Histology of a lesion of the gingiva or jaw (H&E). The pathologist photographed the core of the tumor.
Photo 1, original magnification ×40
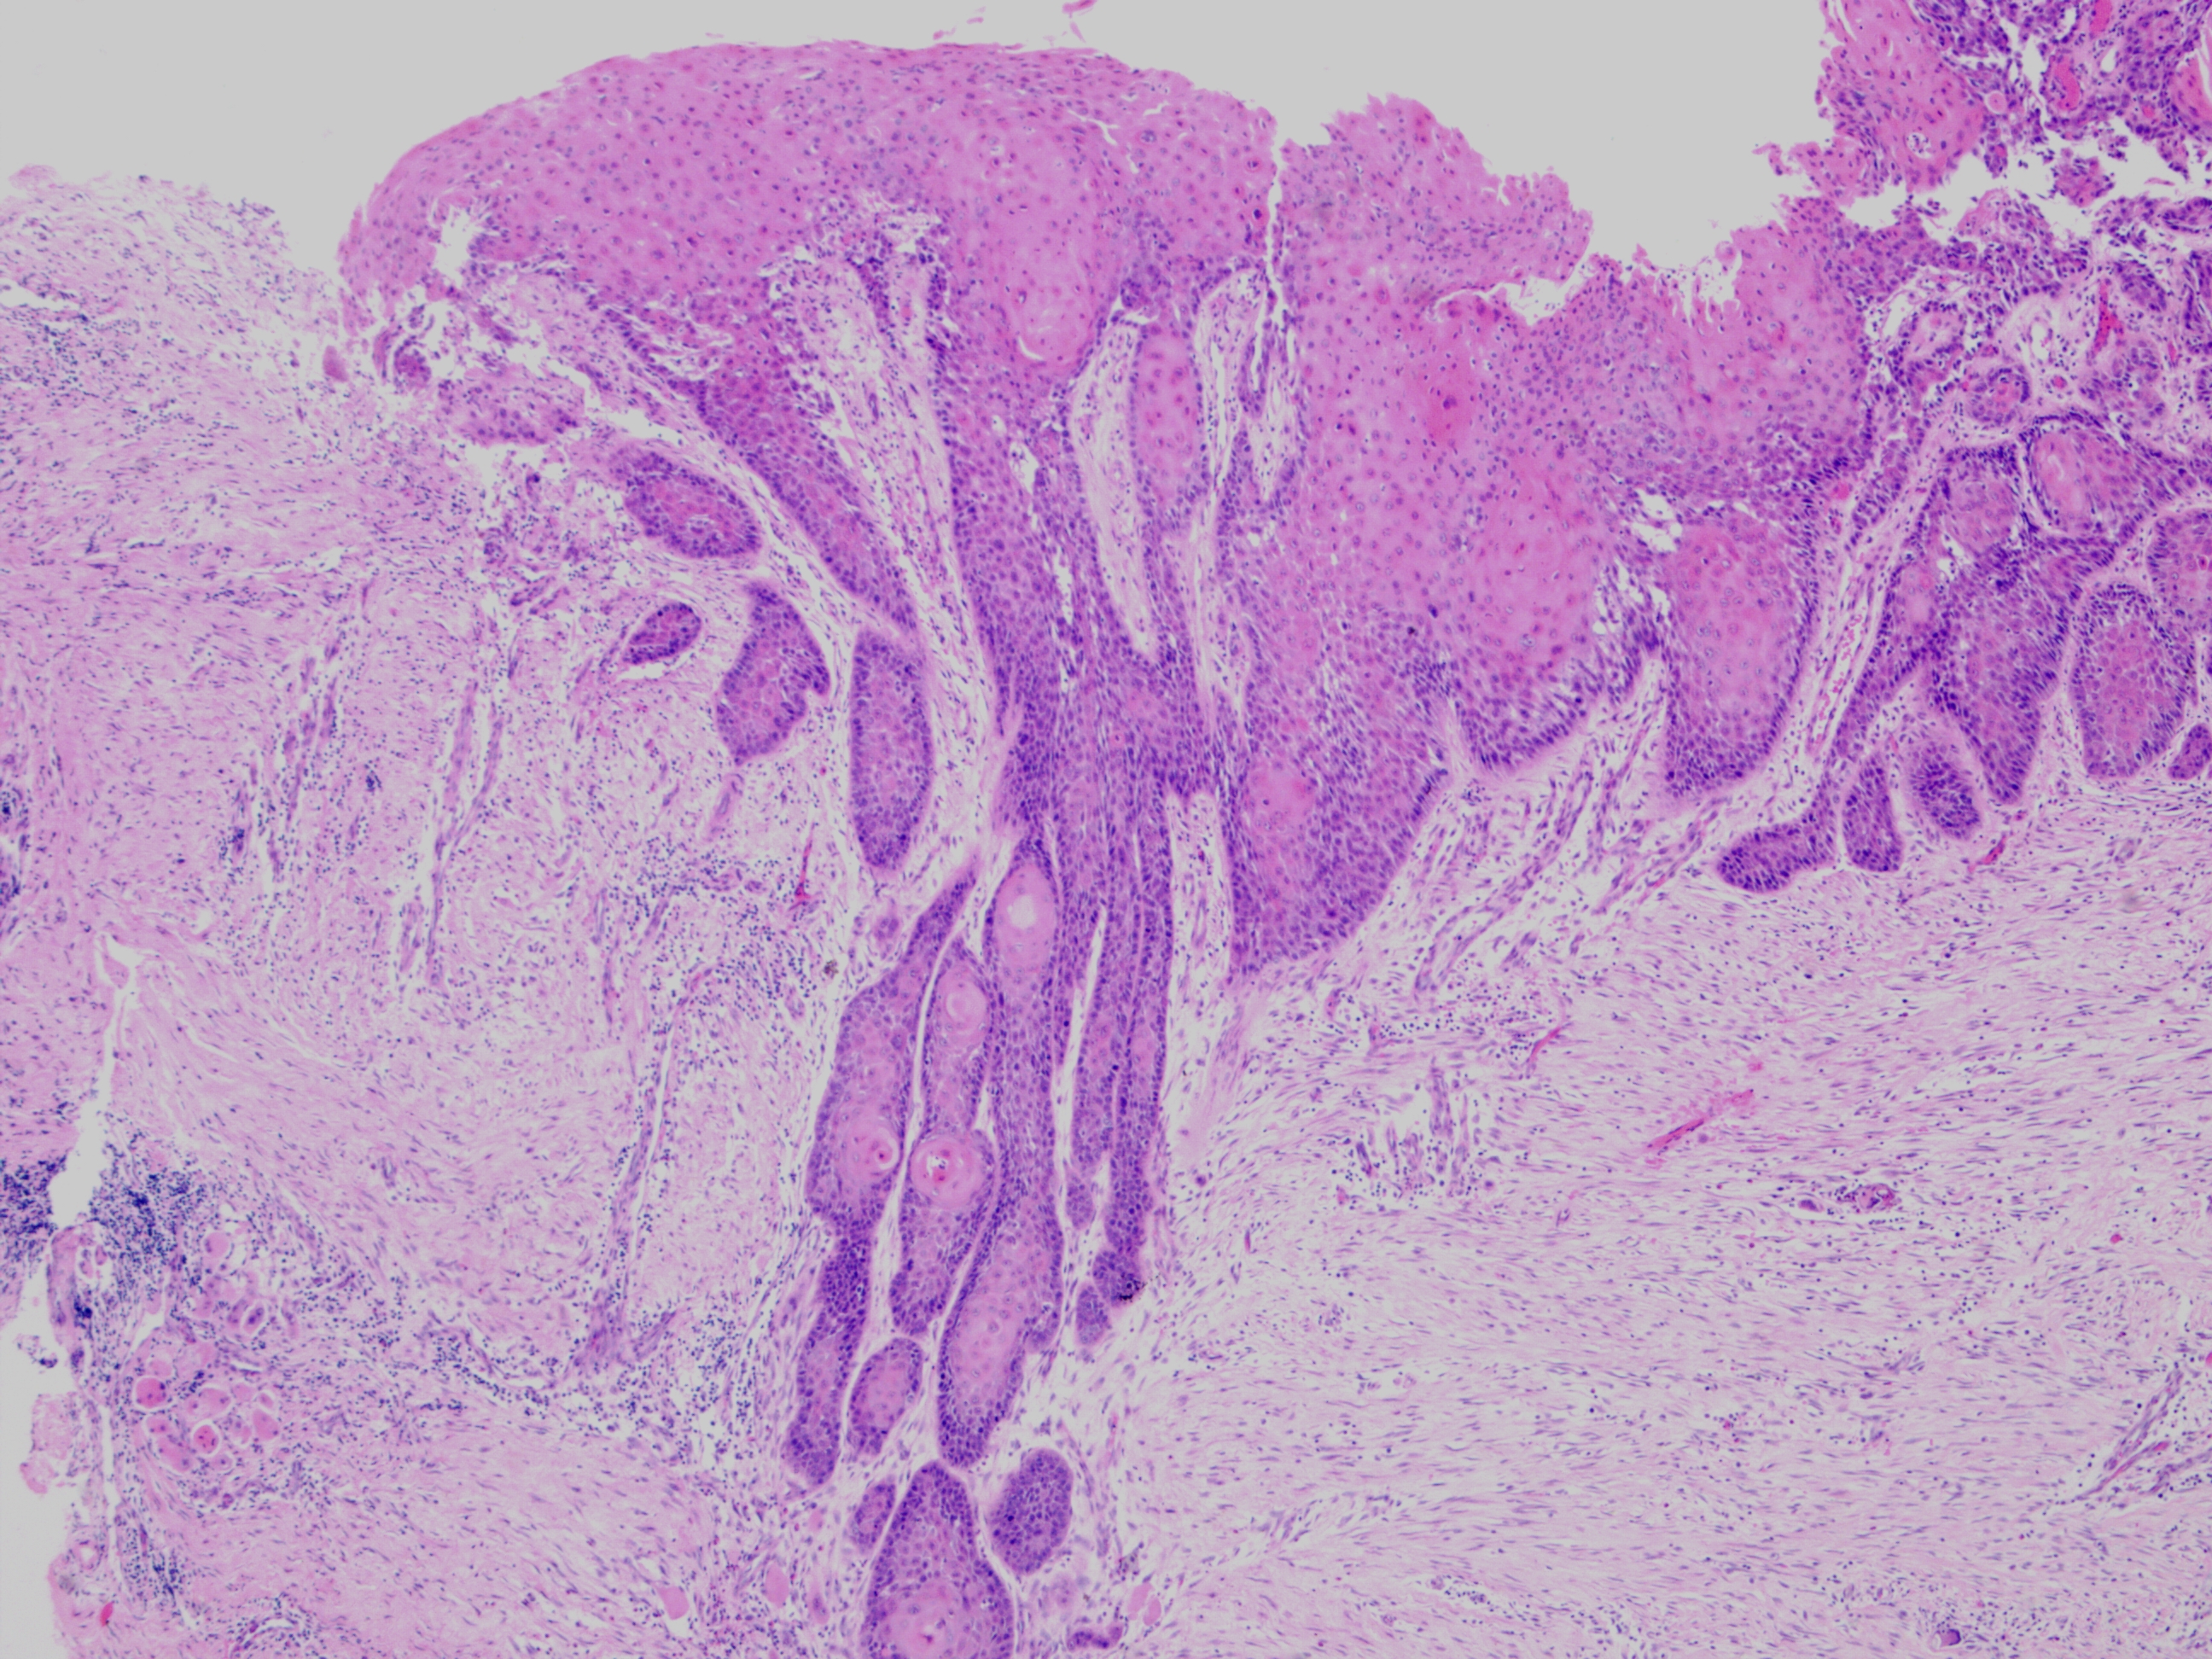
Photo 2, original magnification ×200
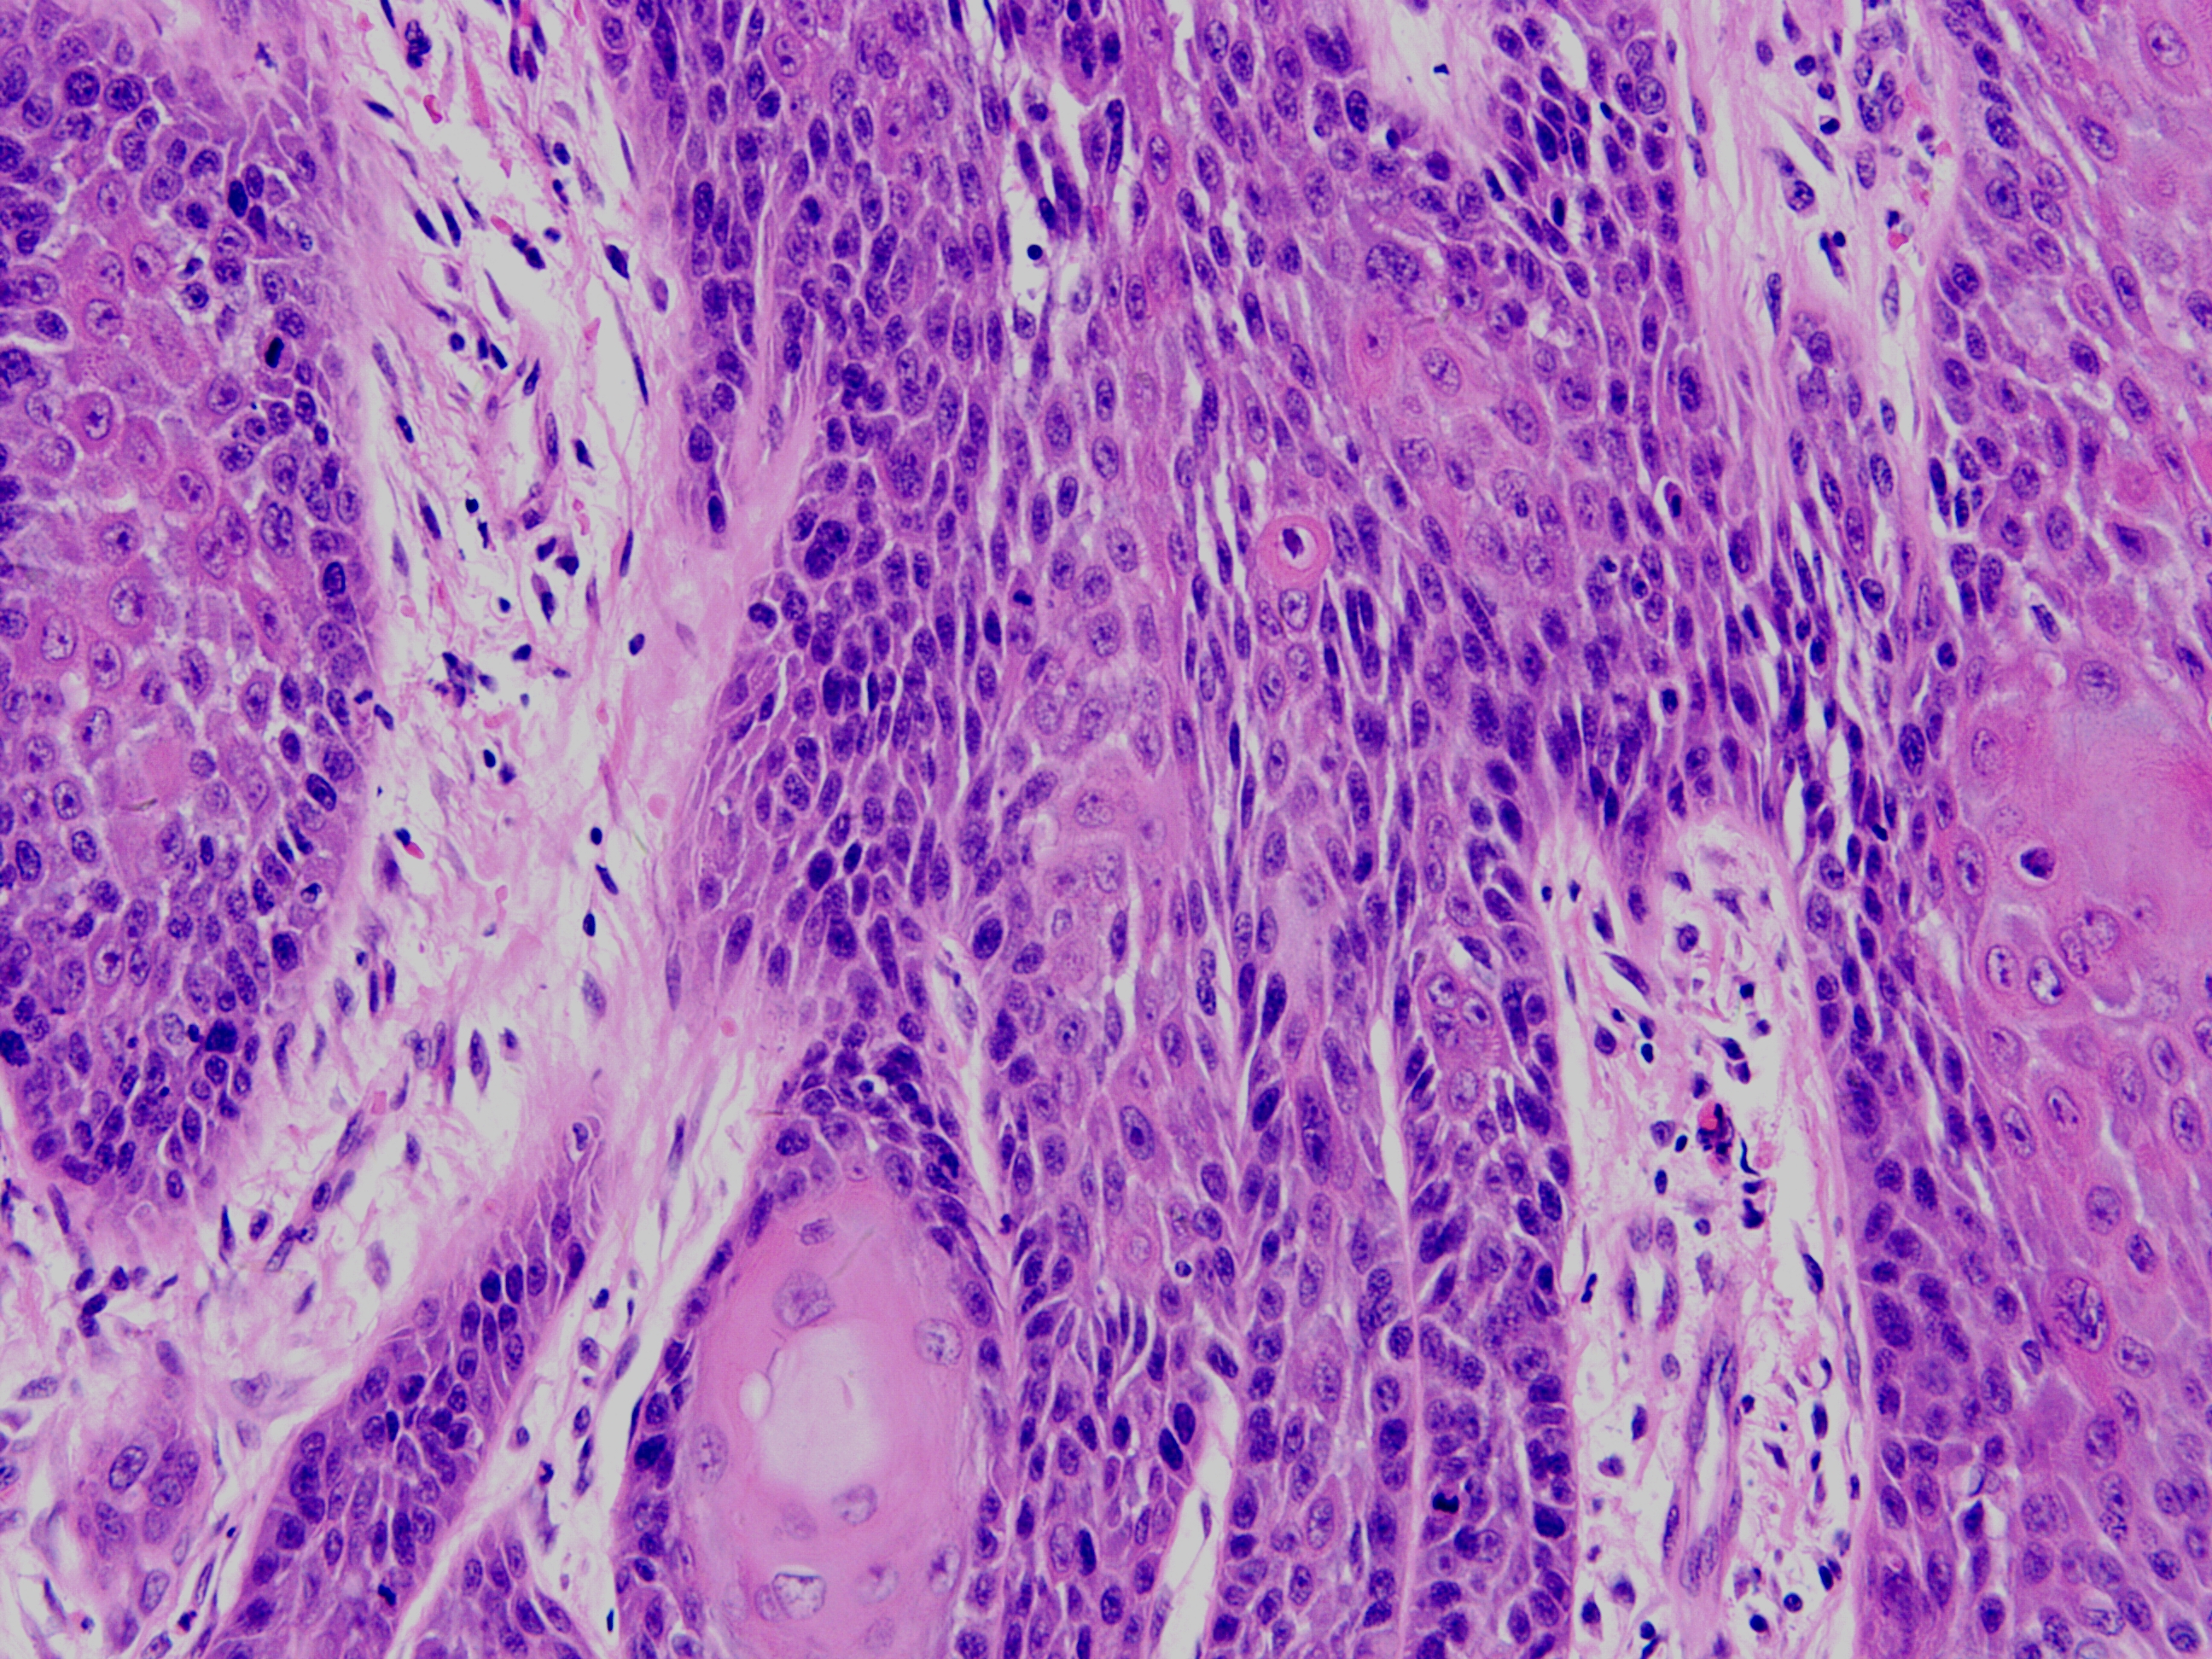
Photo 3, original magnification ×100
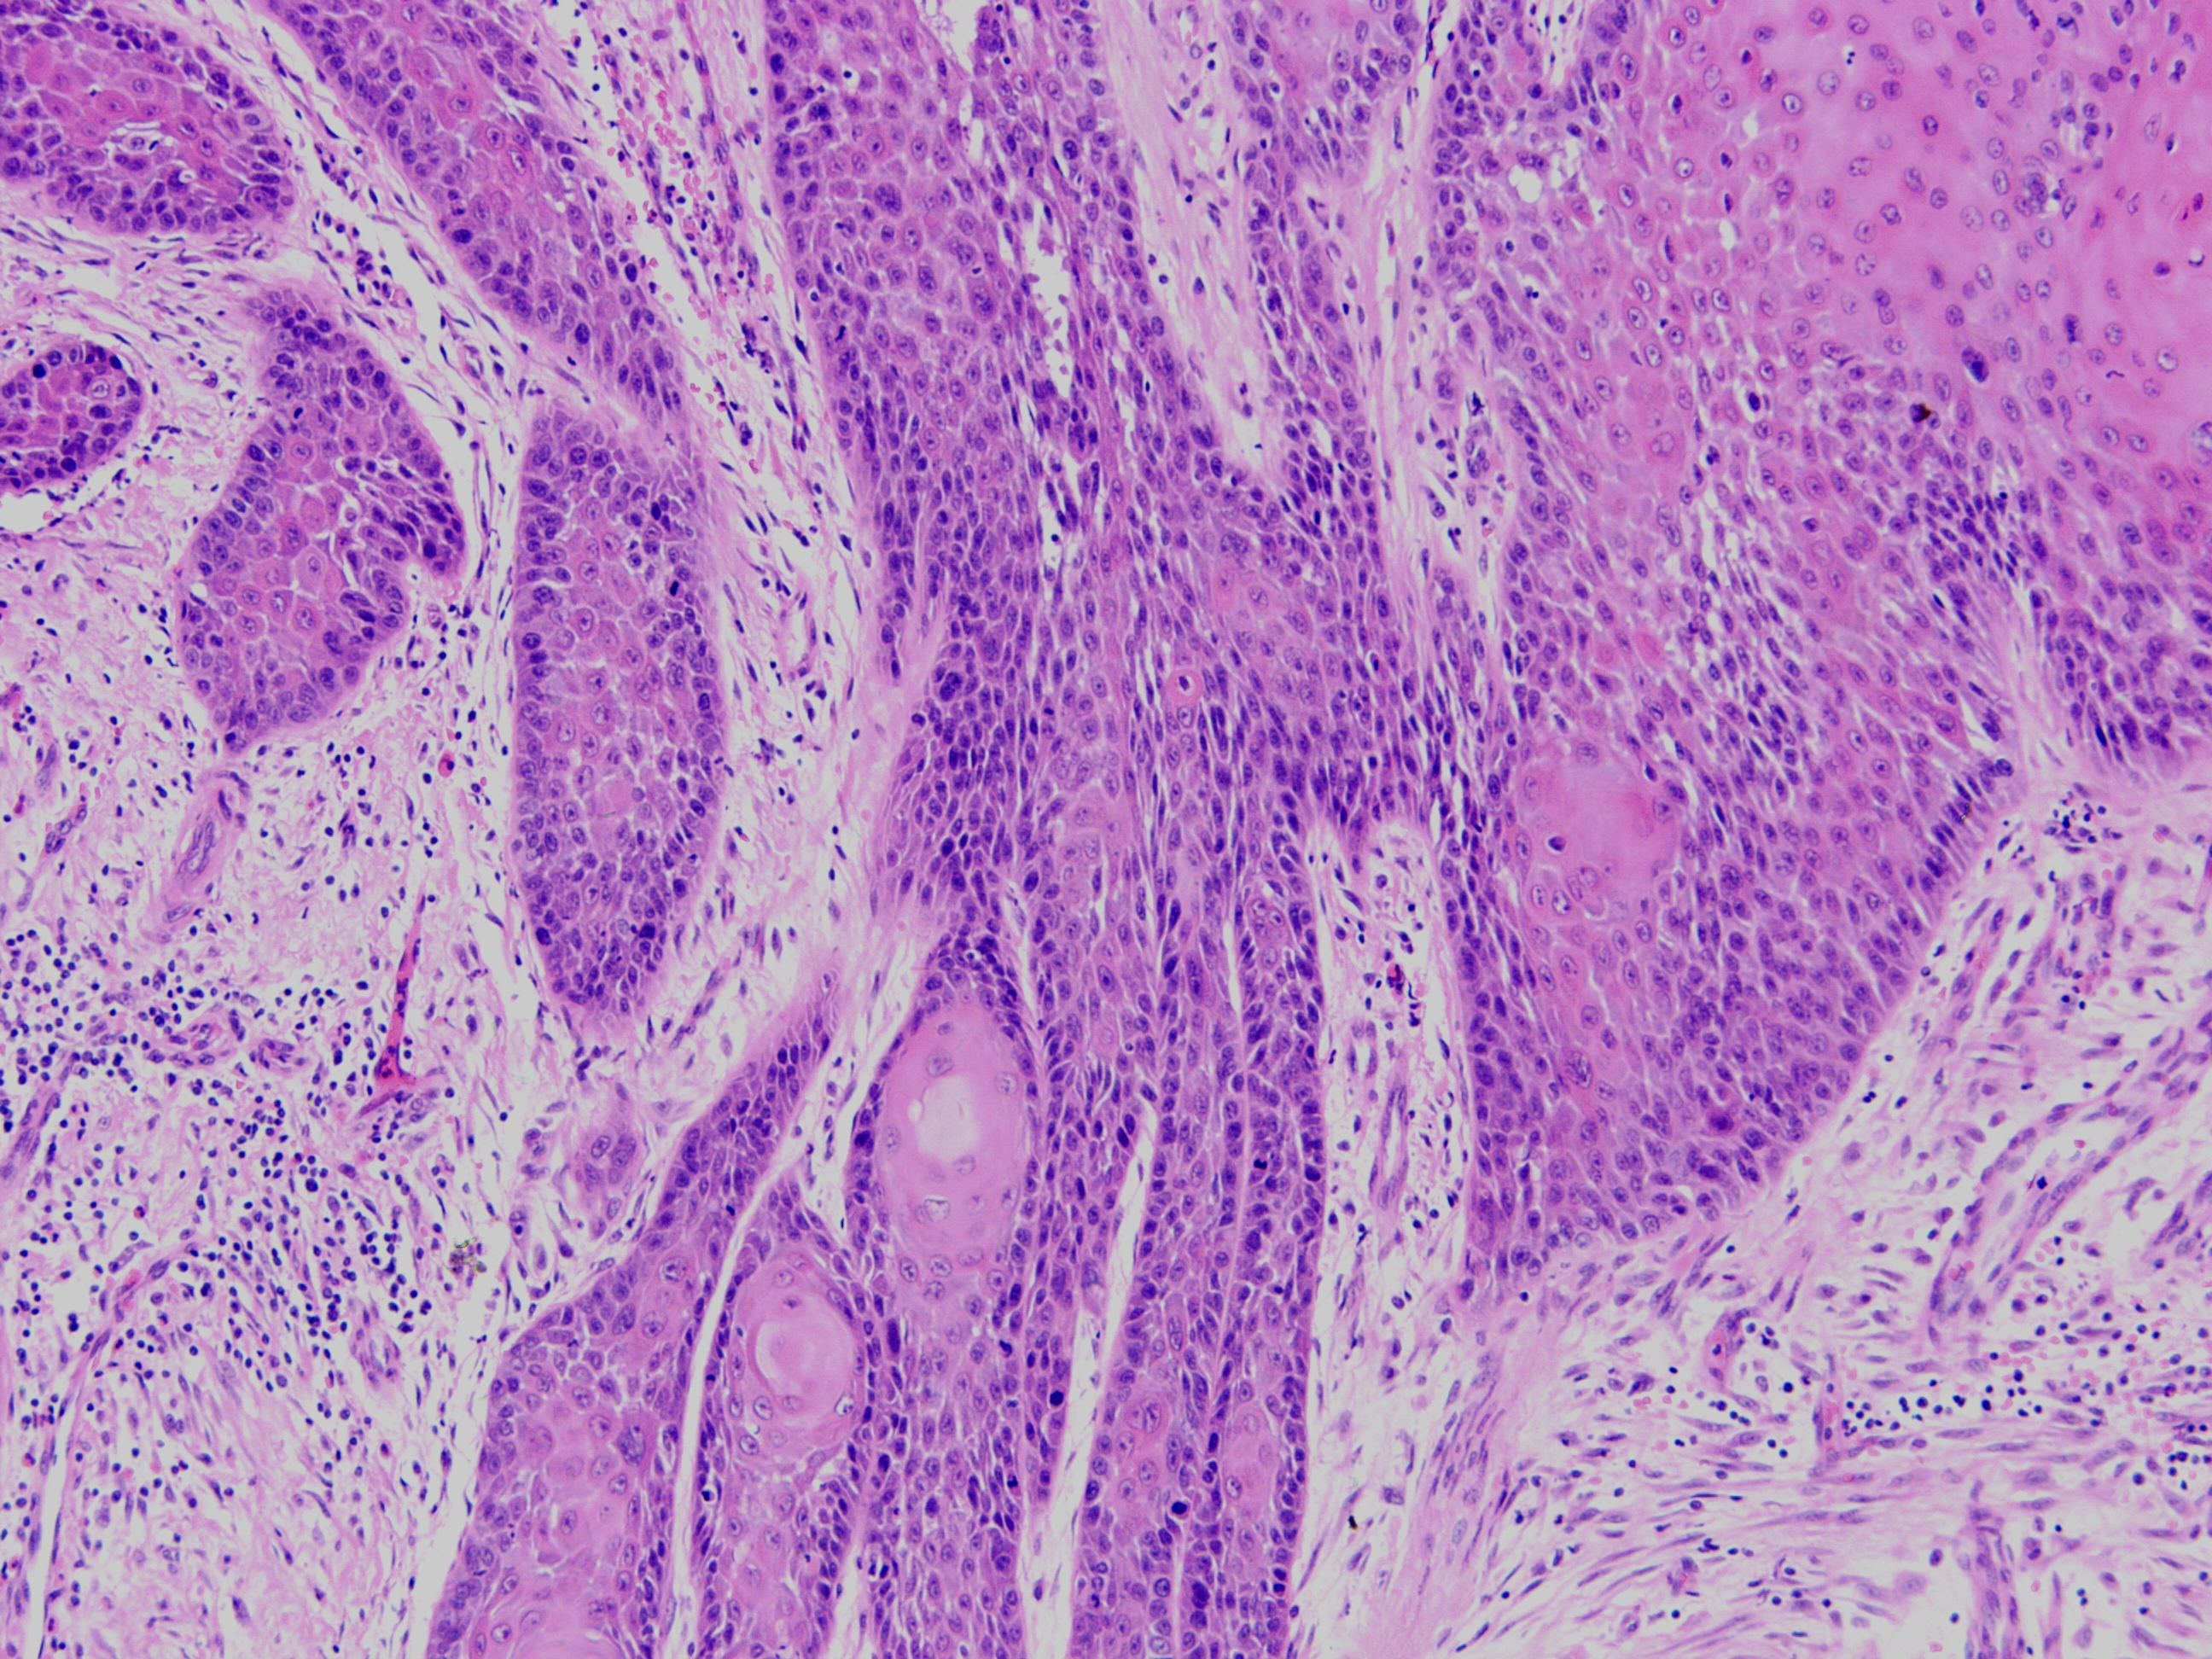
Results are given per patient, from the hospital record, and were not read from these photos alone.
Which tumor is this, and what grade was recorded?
Oral squamous cell carcinoma, well differentiated.
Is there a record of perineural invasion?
No.
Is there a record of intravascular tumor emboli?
No, none was recorded.
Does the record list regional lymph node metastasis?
No, none was recorded.
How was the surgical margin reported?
Negative.